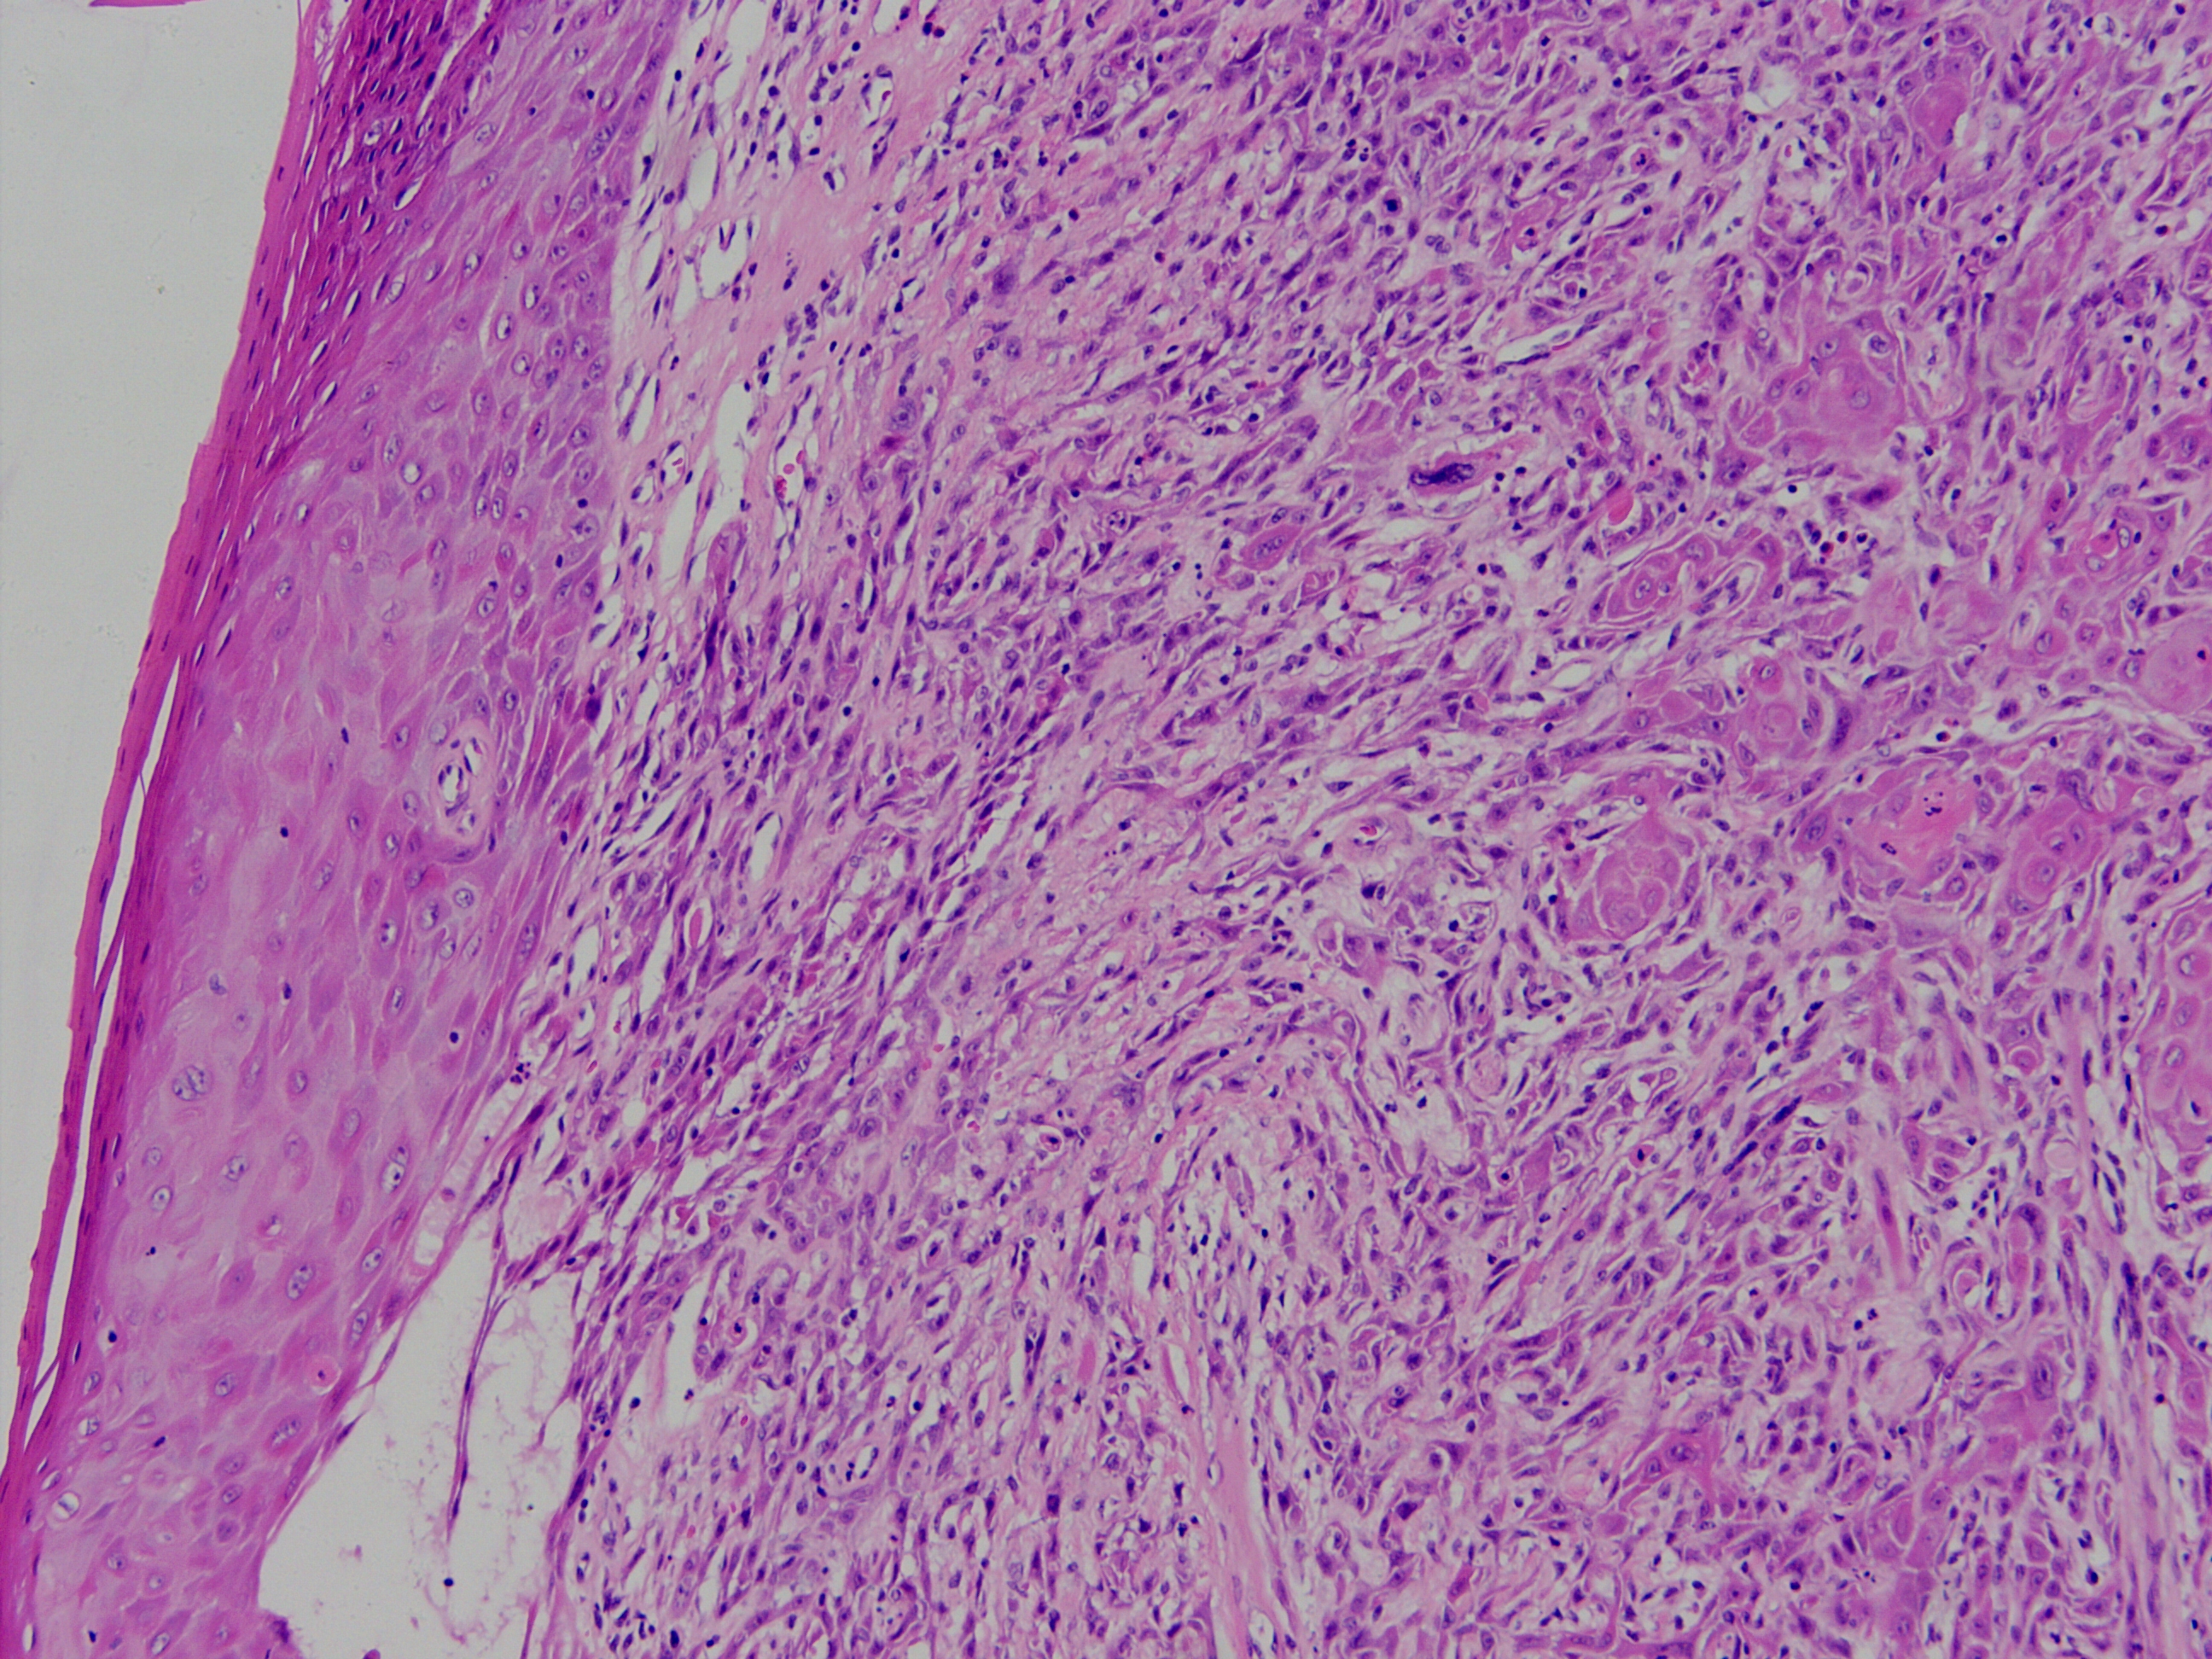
Figure 1. H&E, 10x objective.
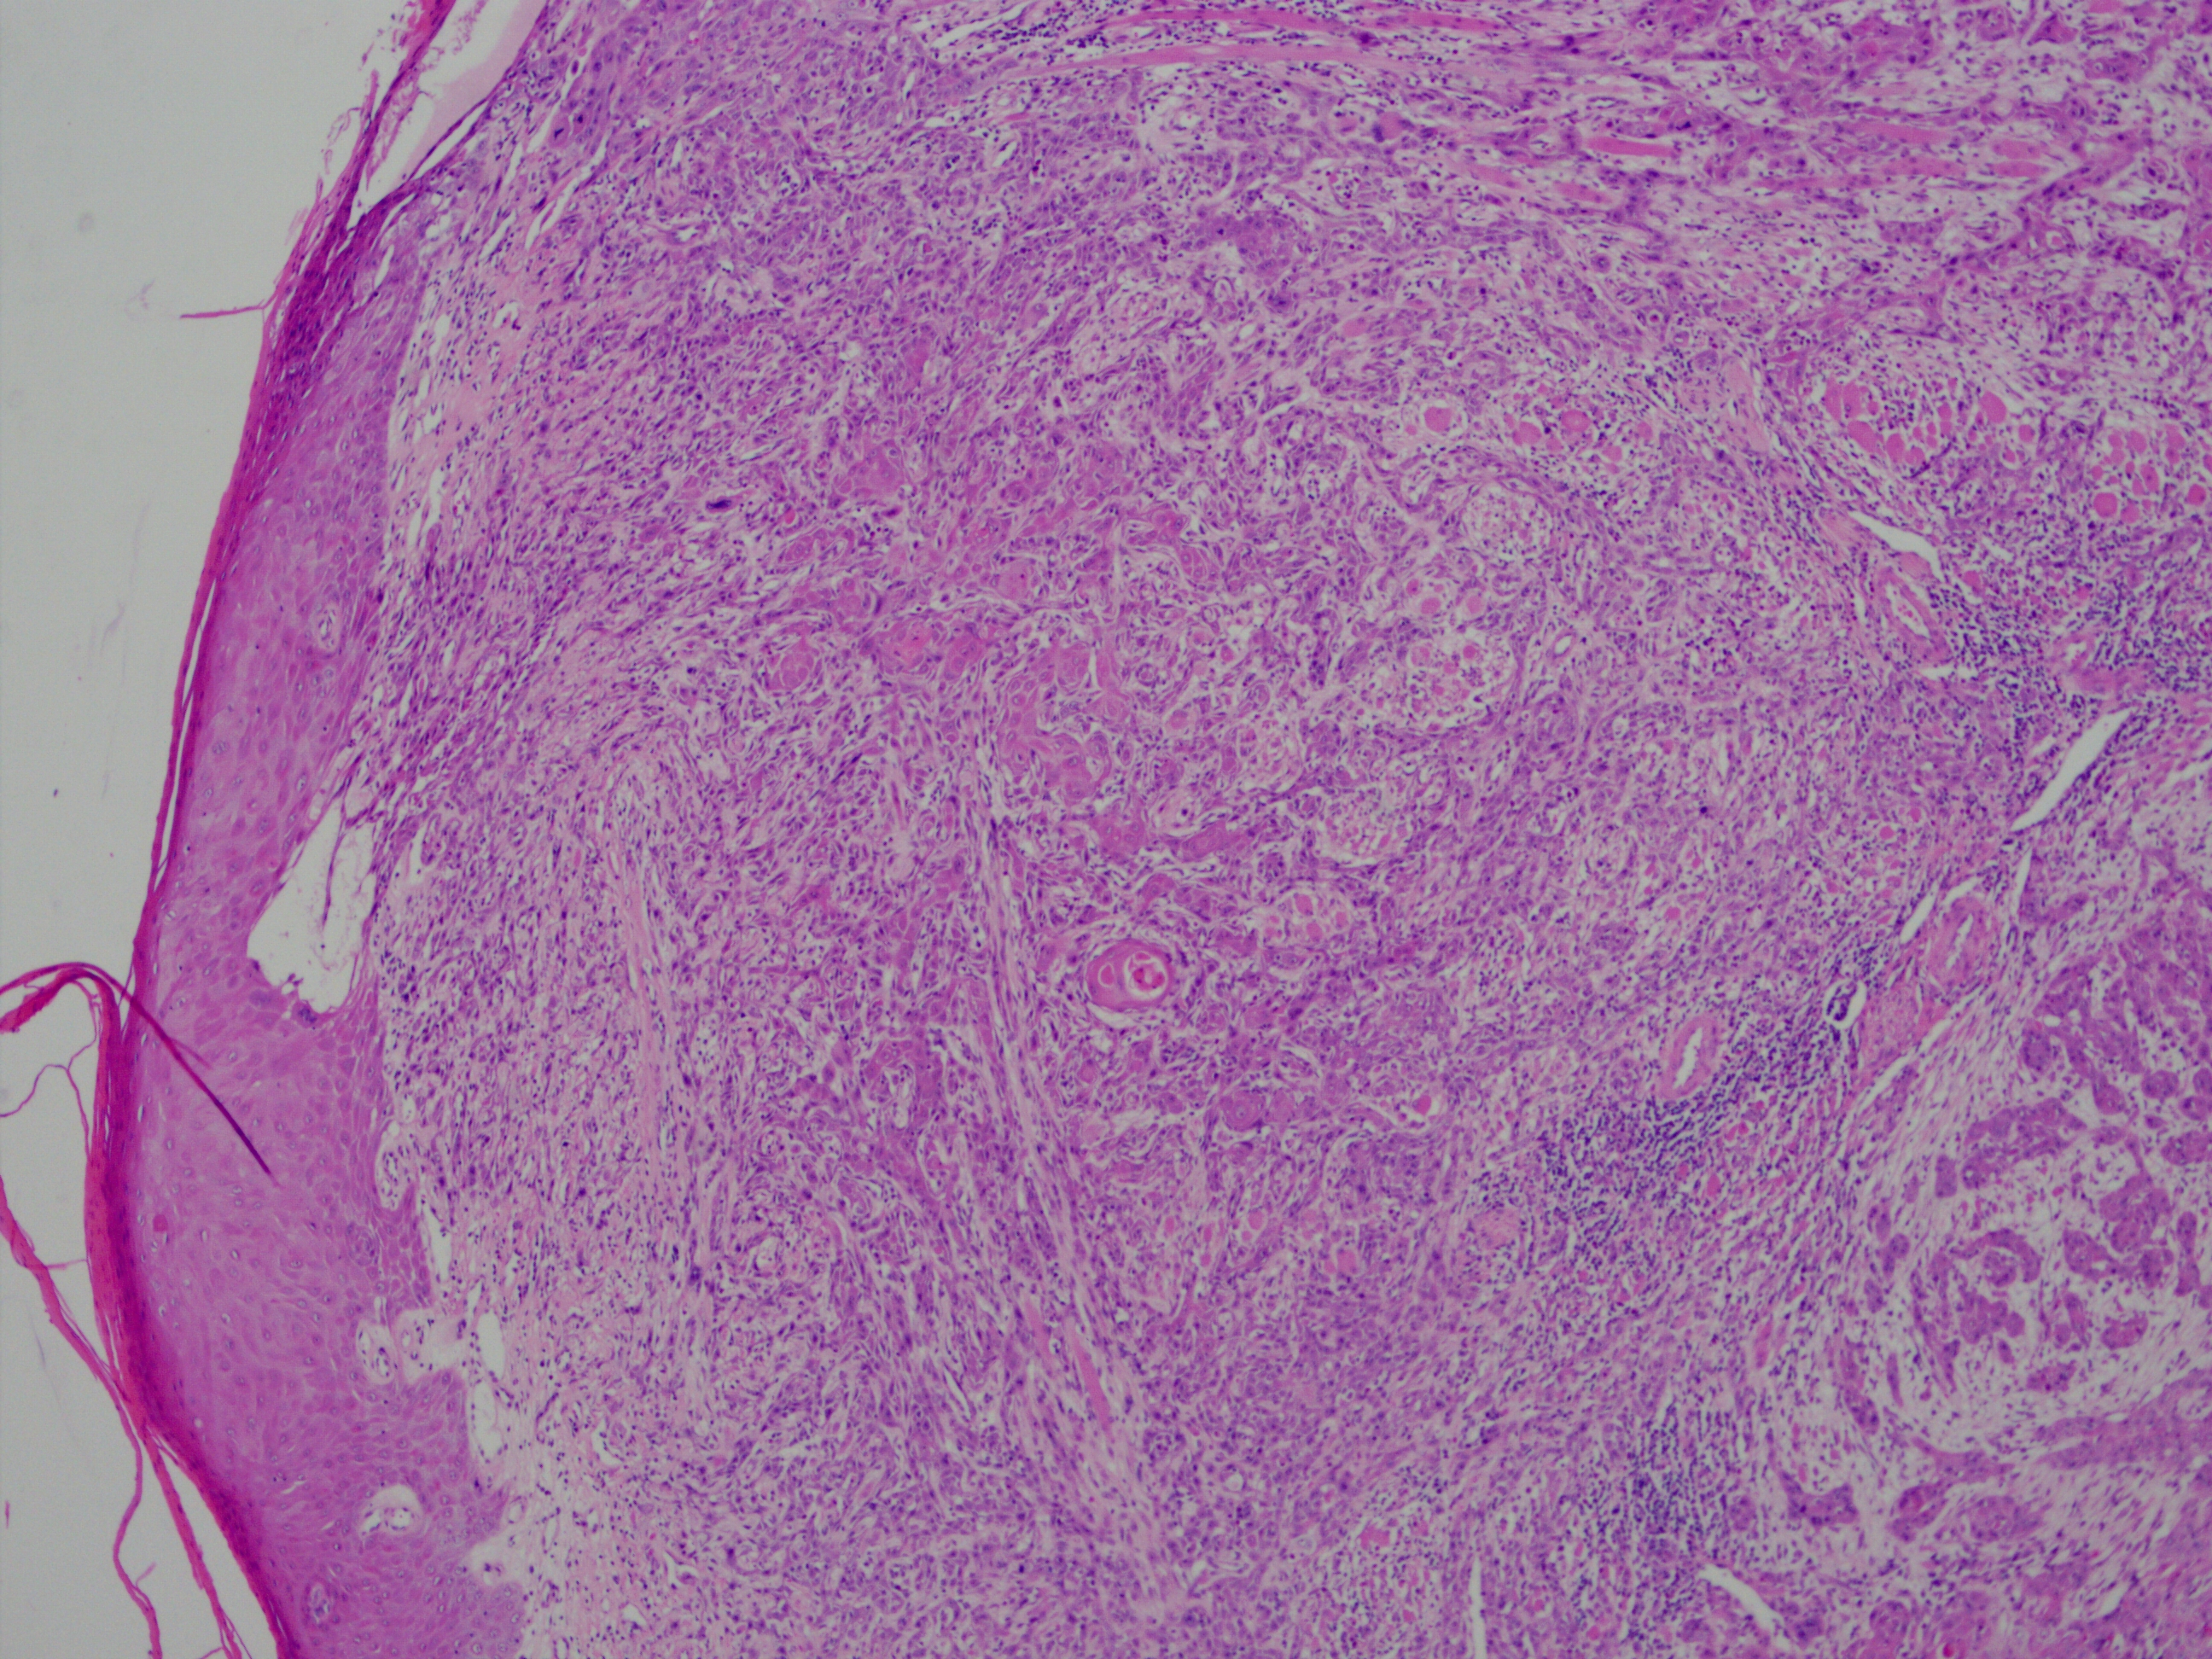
Figure 2. H&E, 4x objective.
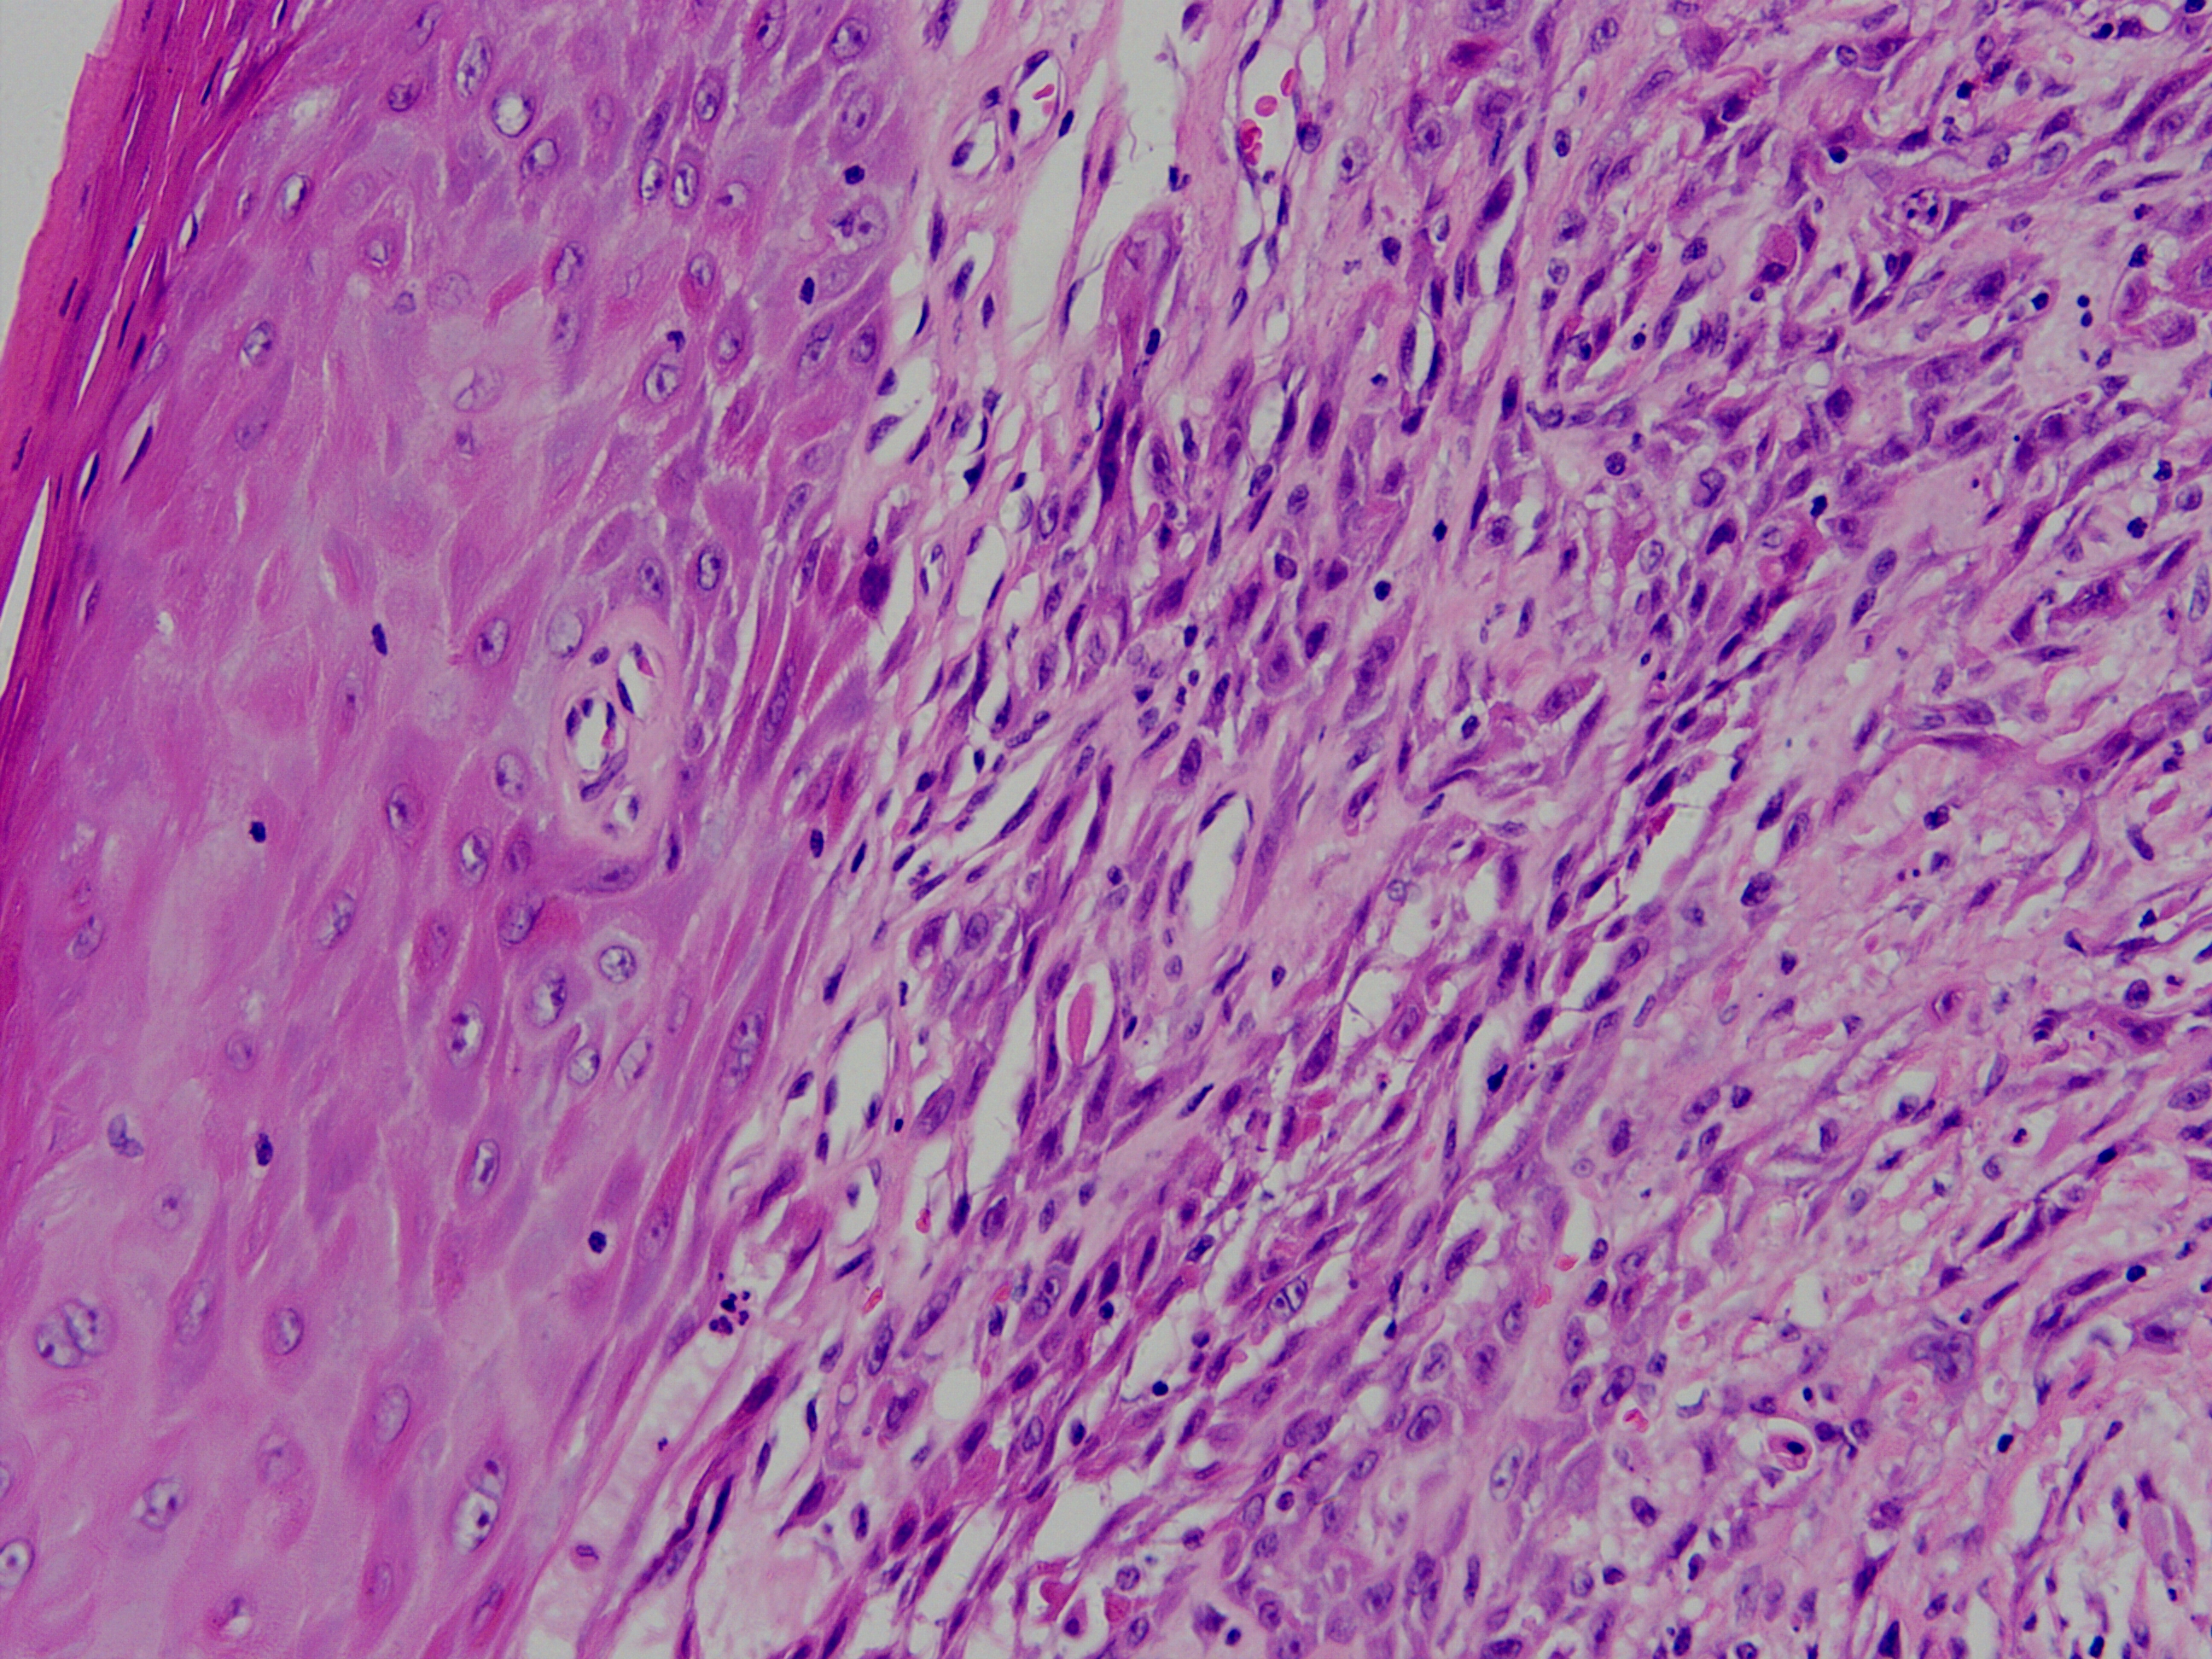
Figure 3. H&E, 20x objective.
H&E-stained tissue from a patient who had surgery for a lesion of the tongue. The photos show the tumor.
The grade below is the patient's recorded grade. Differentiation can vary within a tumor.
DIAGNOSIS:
Moderately differentiated oral squamous cell carcinoma.